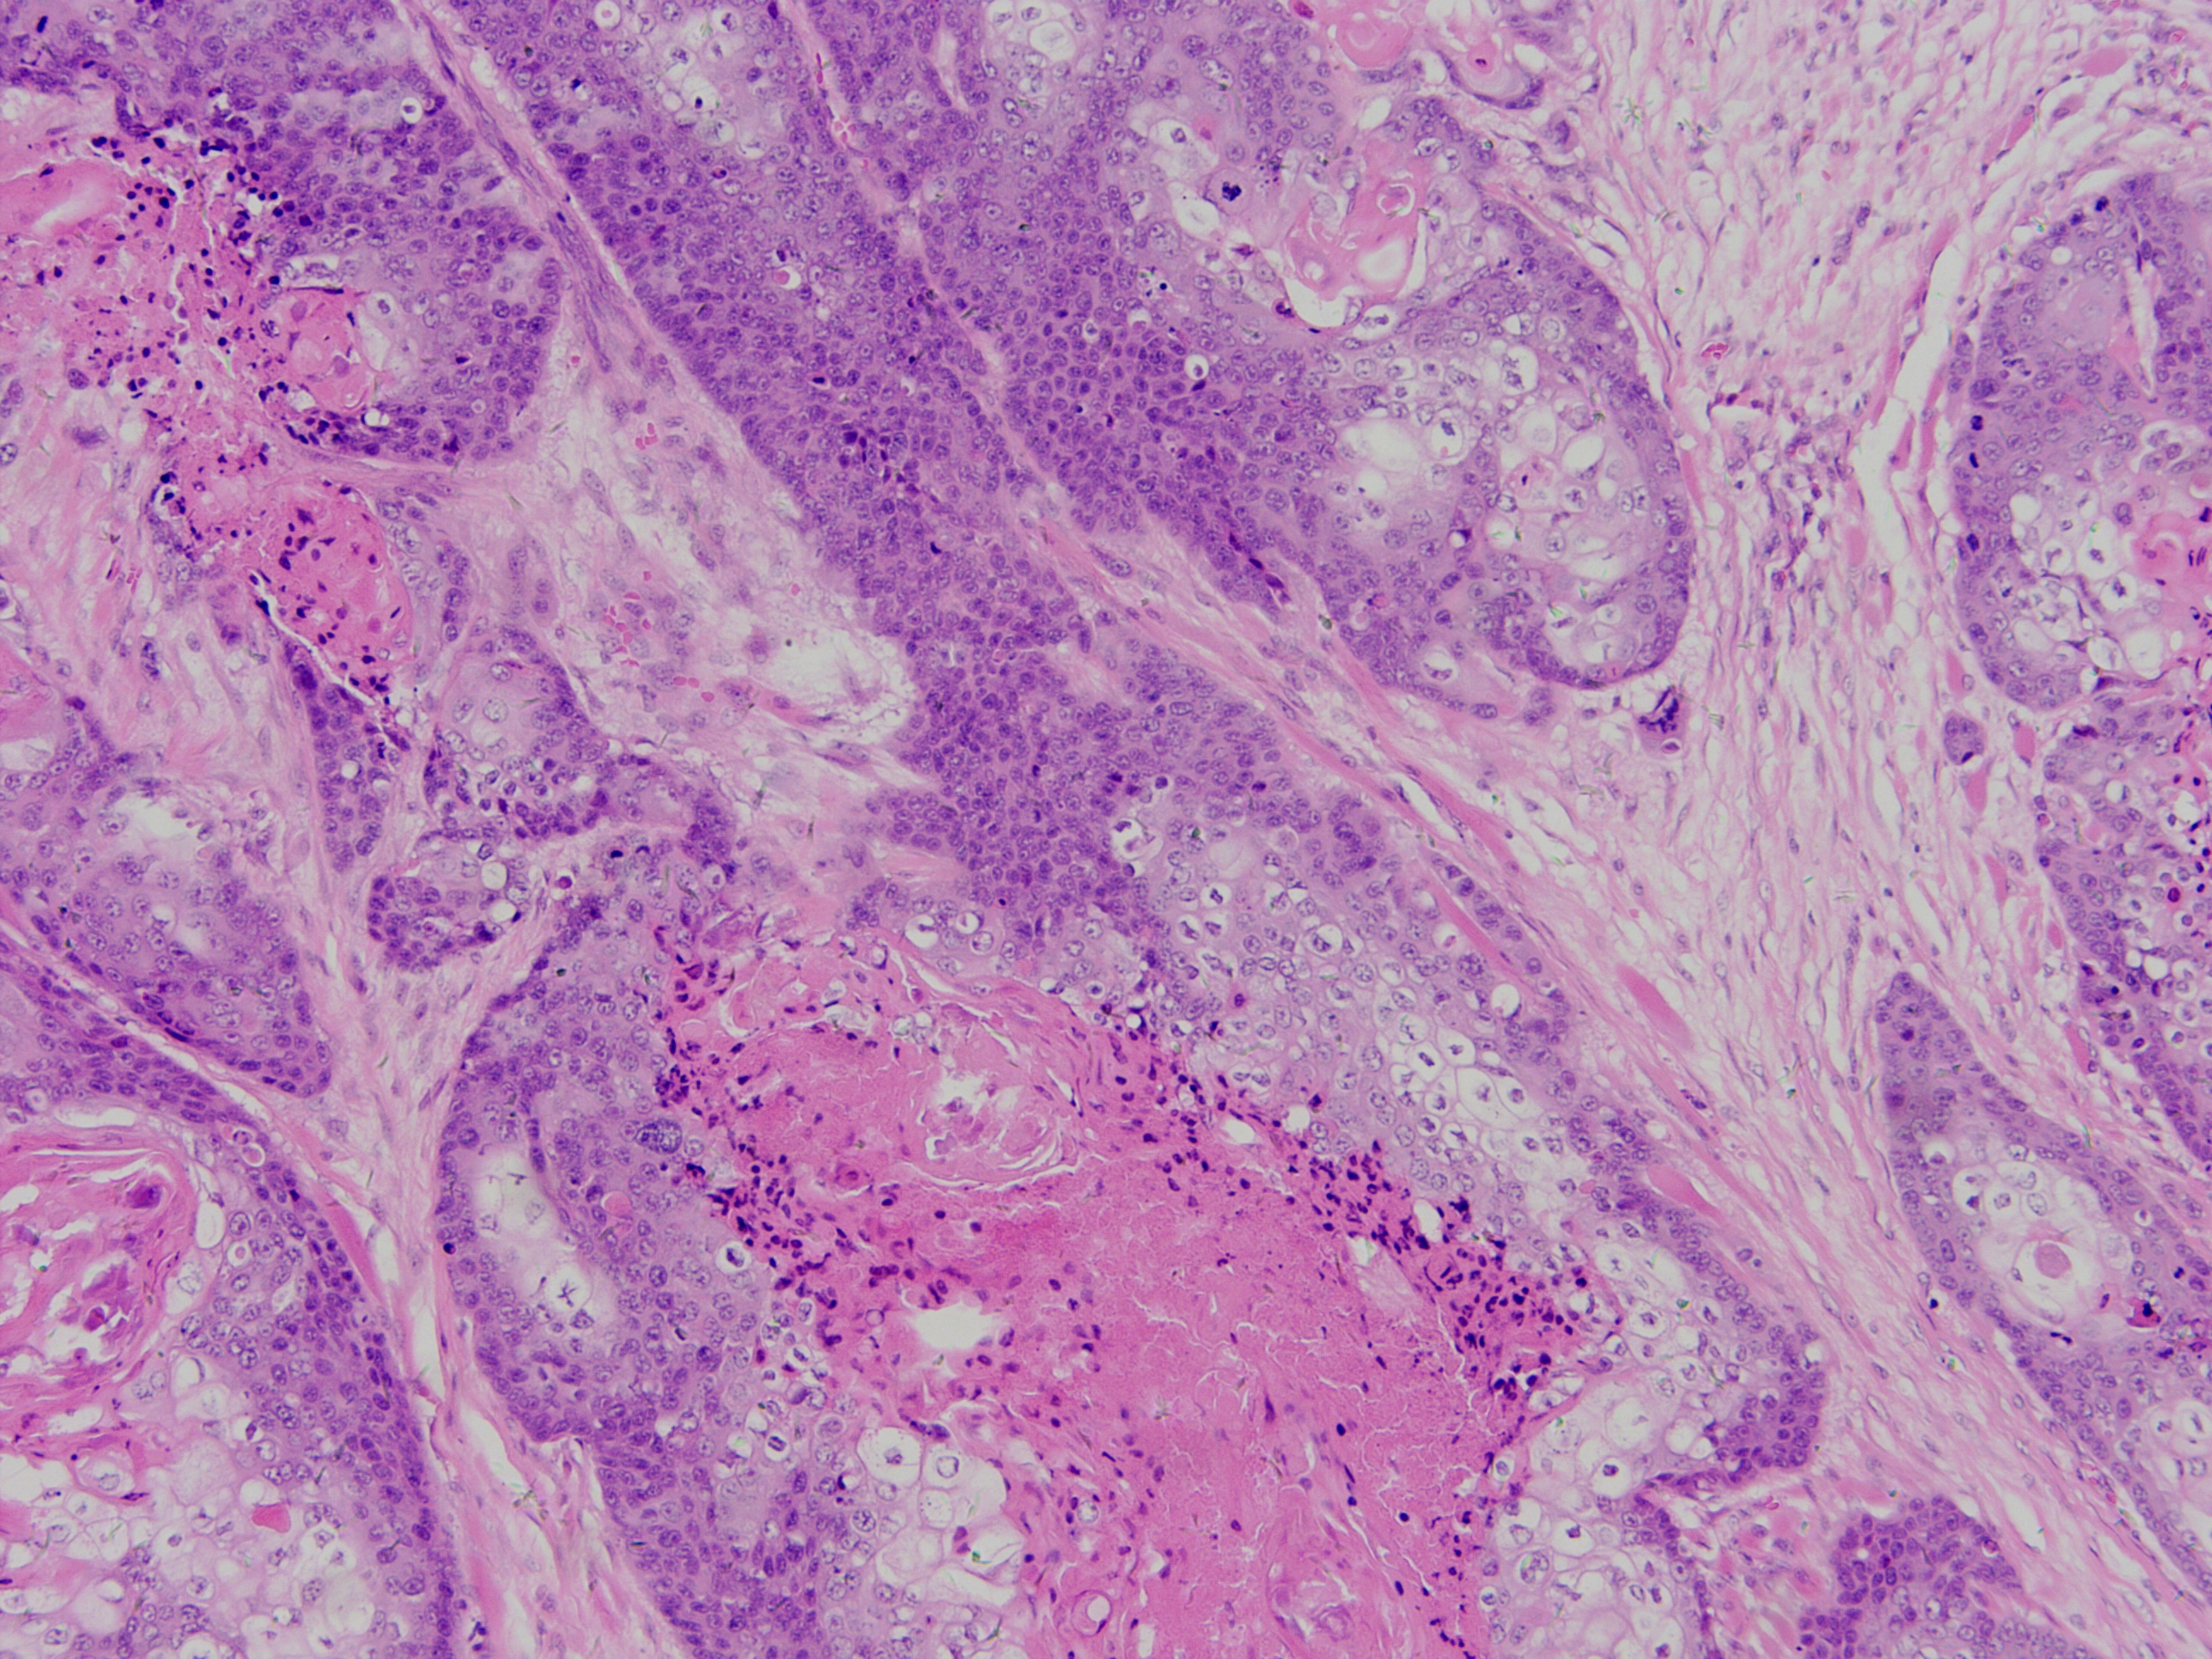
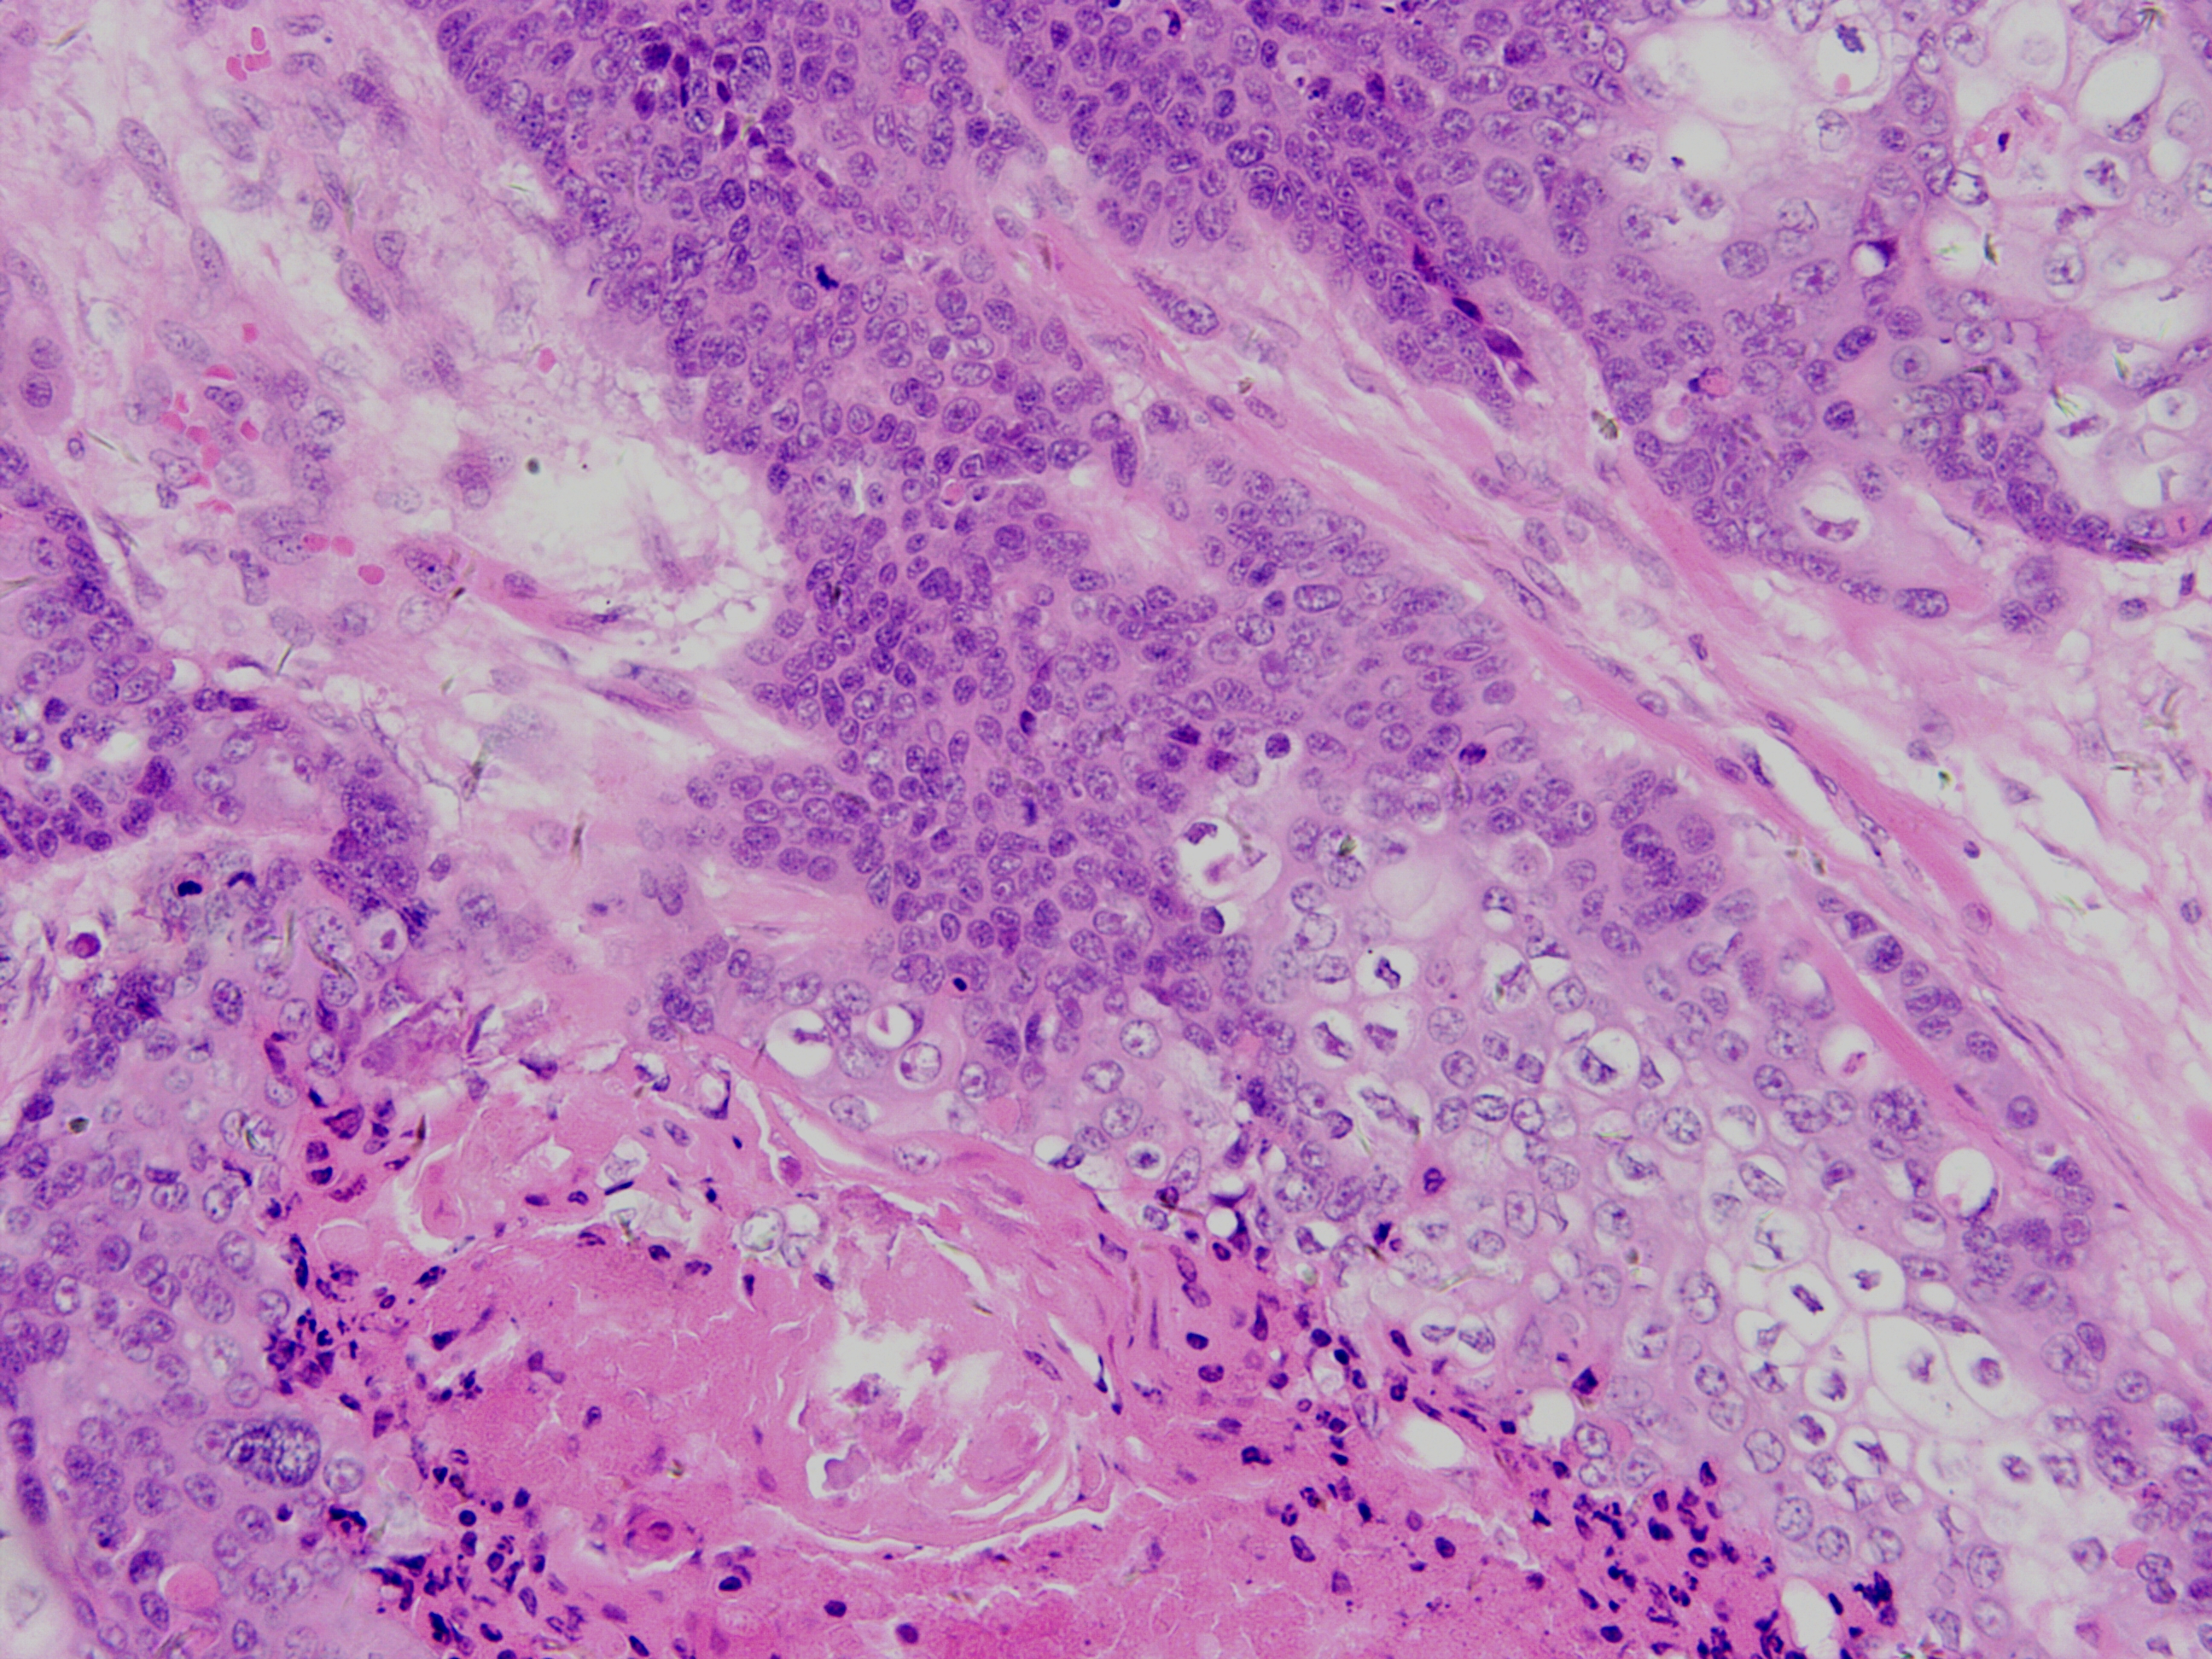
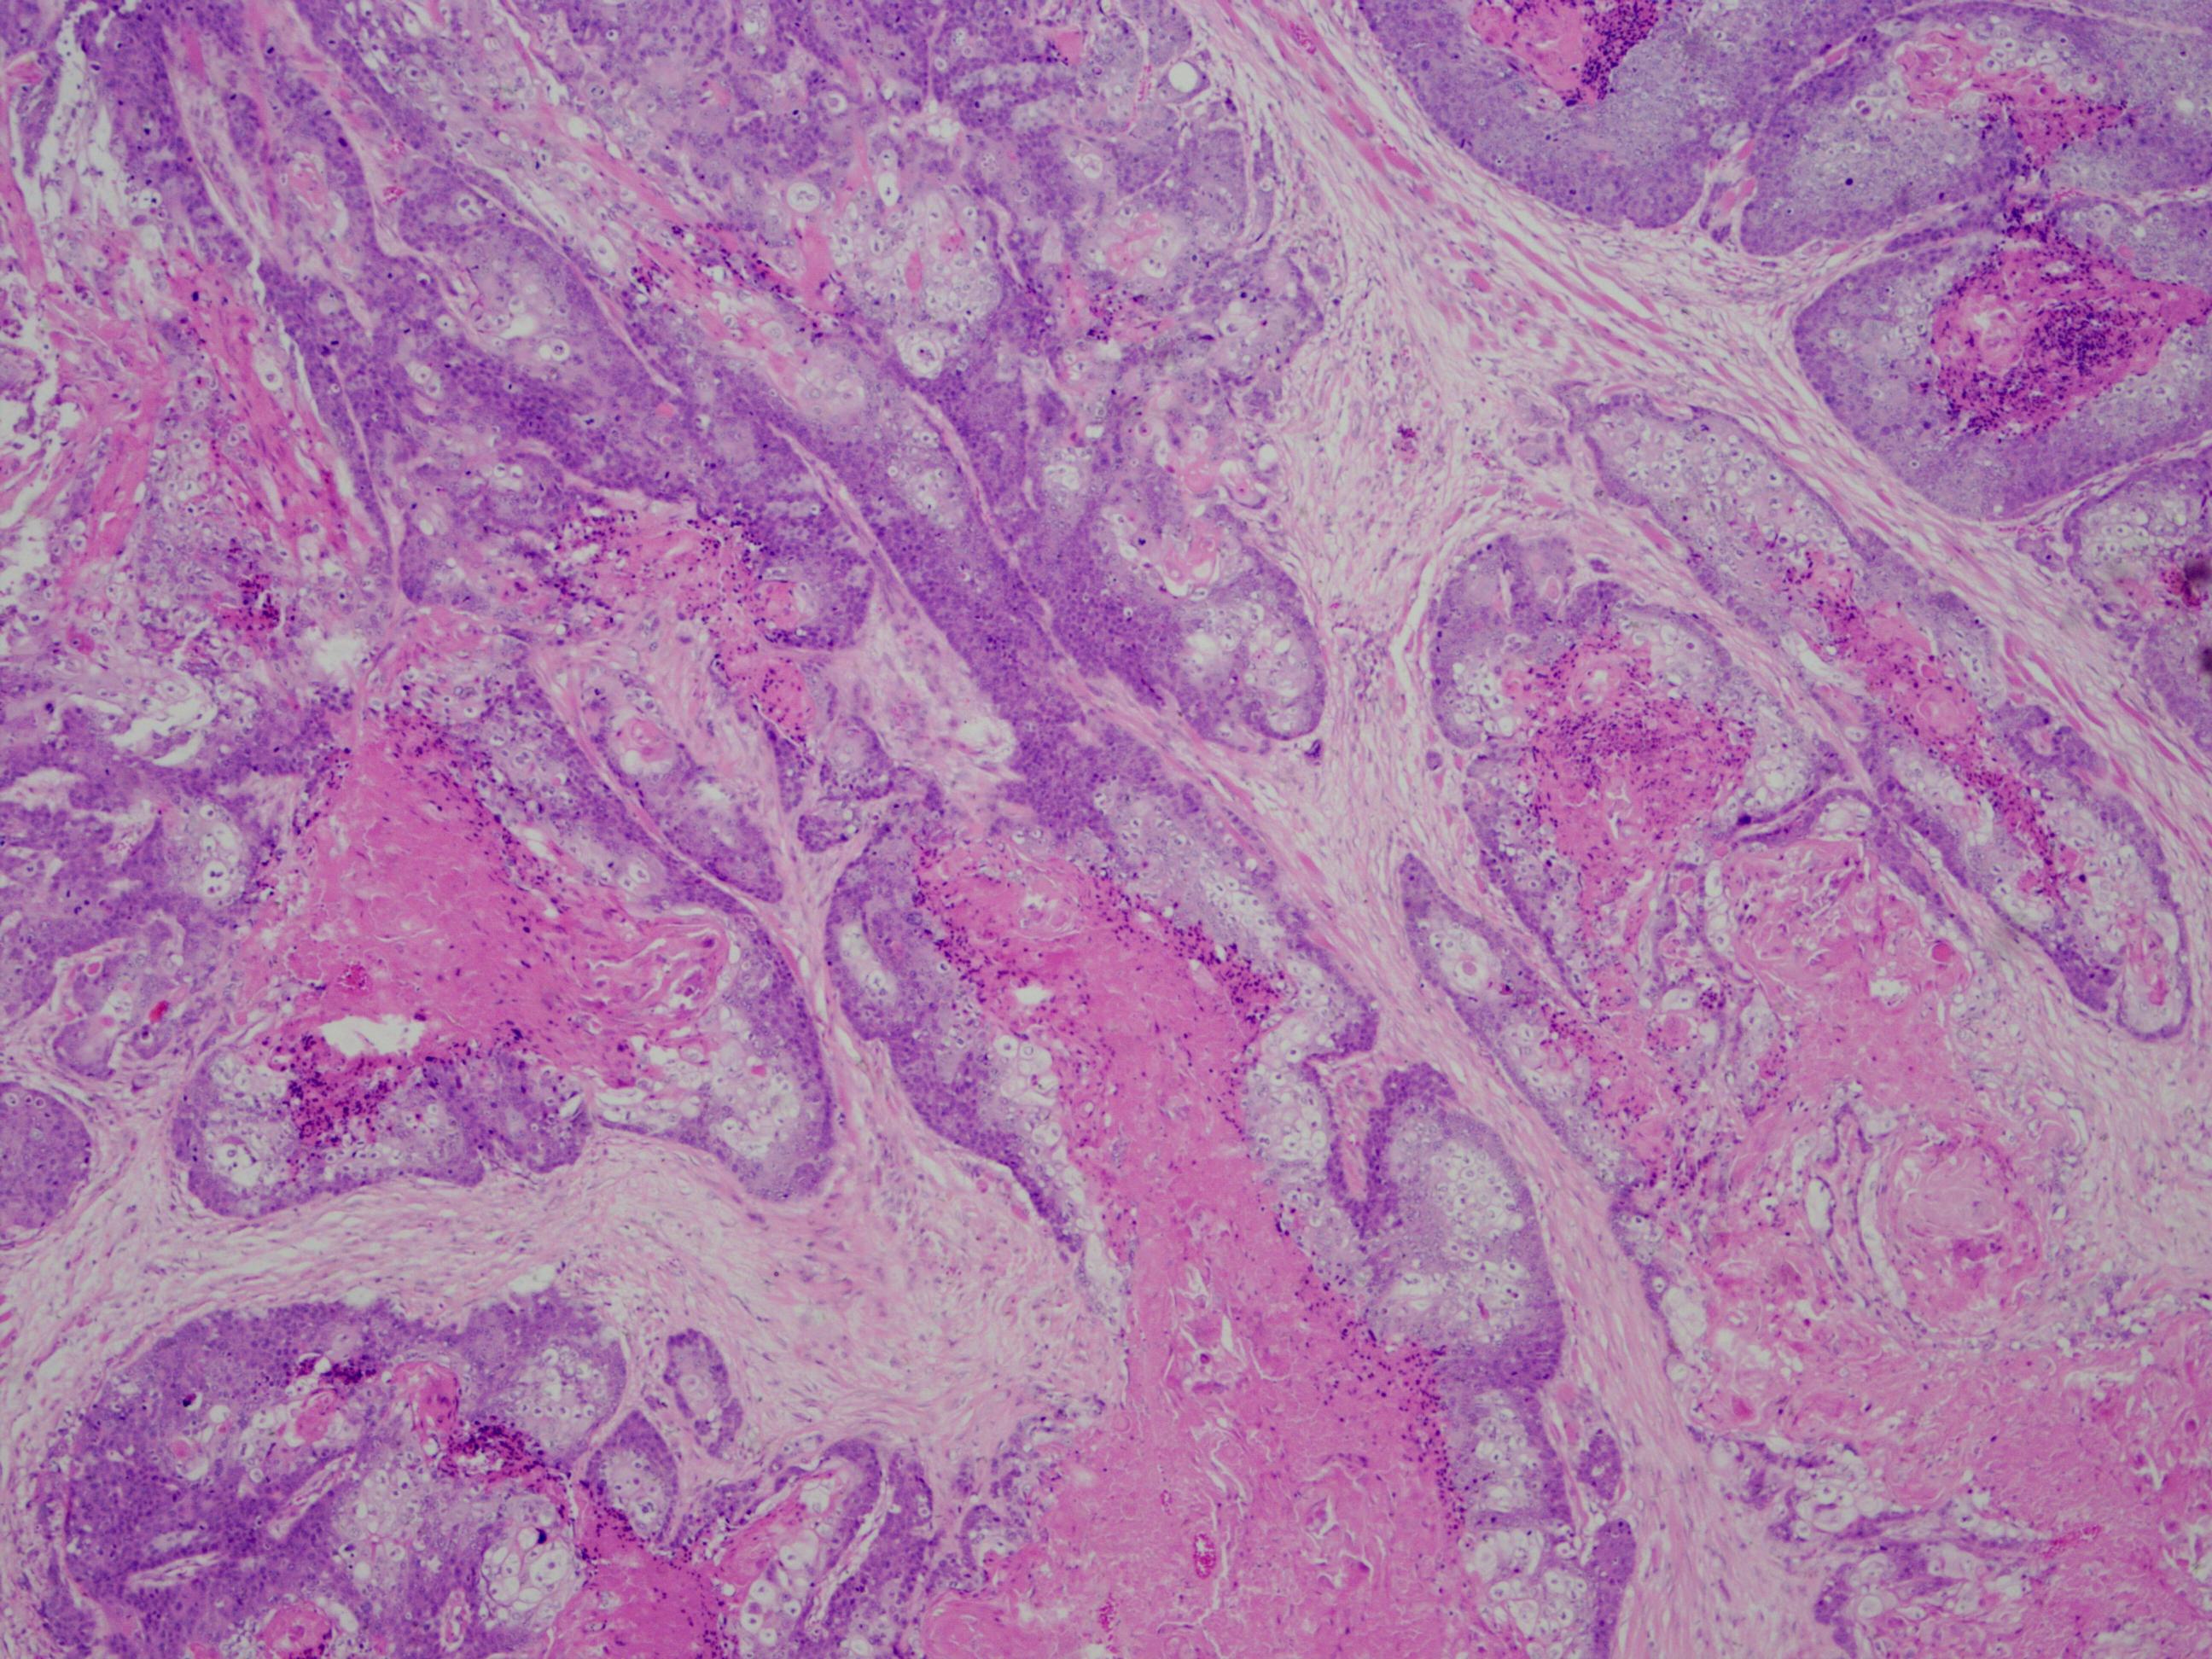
Three views of one area at ×100, ×200 and ×40, in that order: a lesion removed from the tongue, stained with H&E, showing the core of the tumor.
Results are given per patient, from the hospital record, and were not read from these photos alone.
The tumor was diagnosed as moderately differentiated squamous cell carcinoma of the tongue. The record does not list vascular invasion, perineural invasion or regional lymph node metastasis. The surgical margin was clear of tumor.